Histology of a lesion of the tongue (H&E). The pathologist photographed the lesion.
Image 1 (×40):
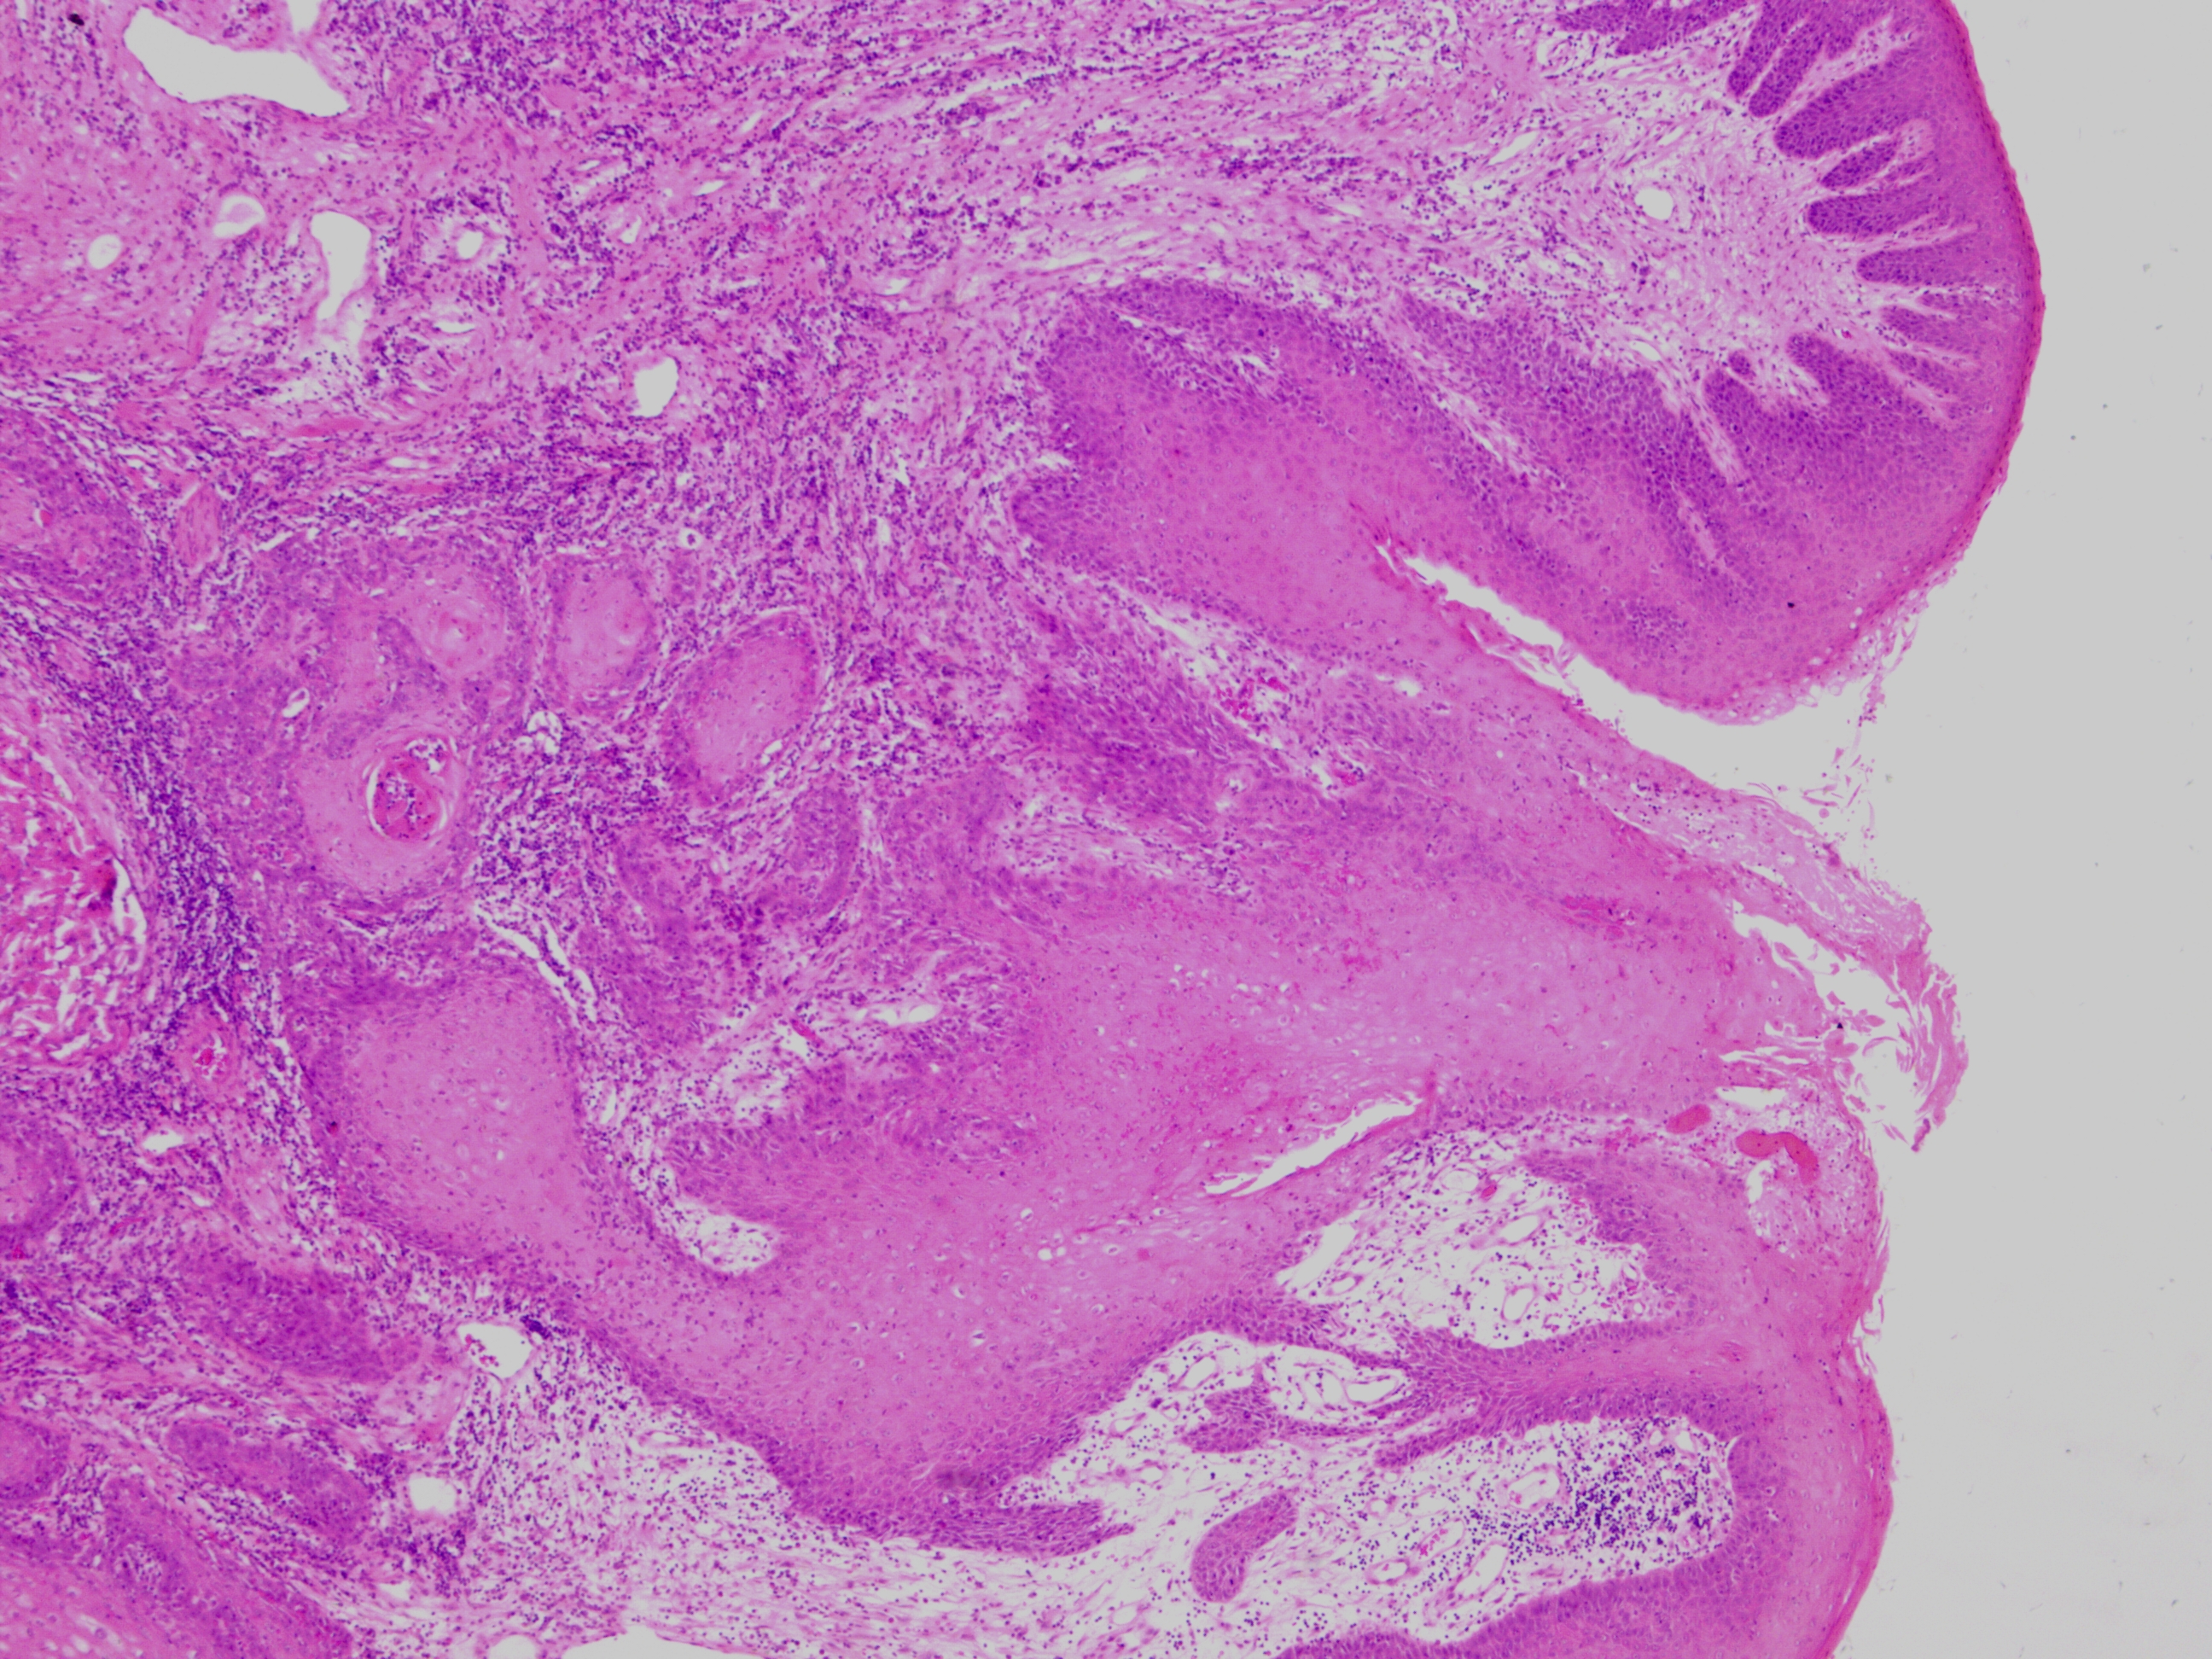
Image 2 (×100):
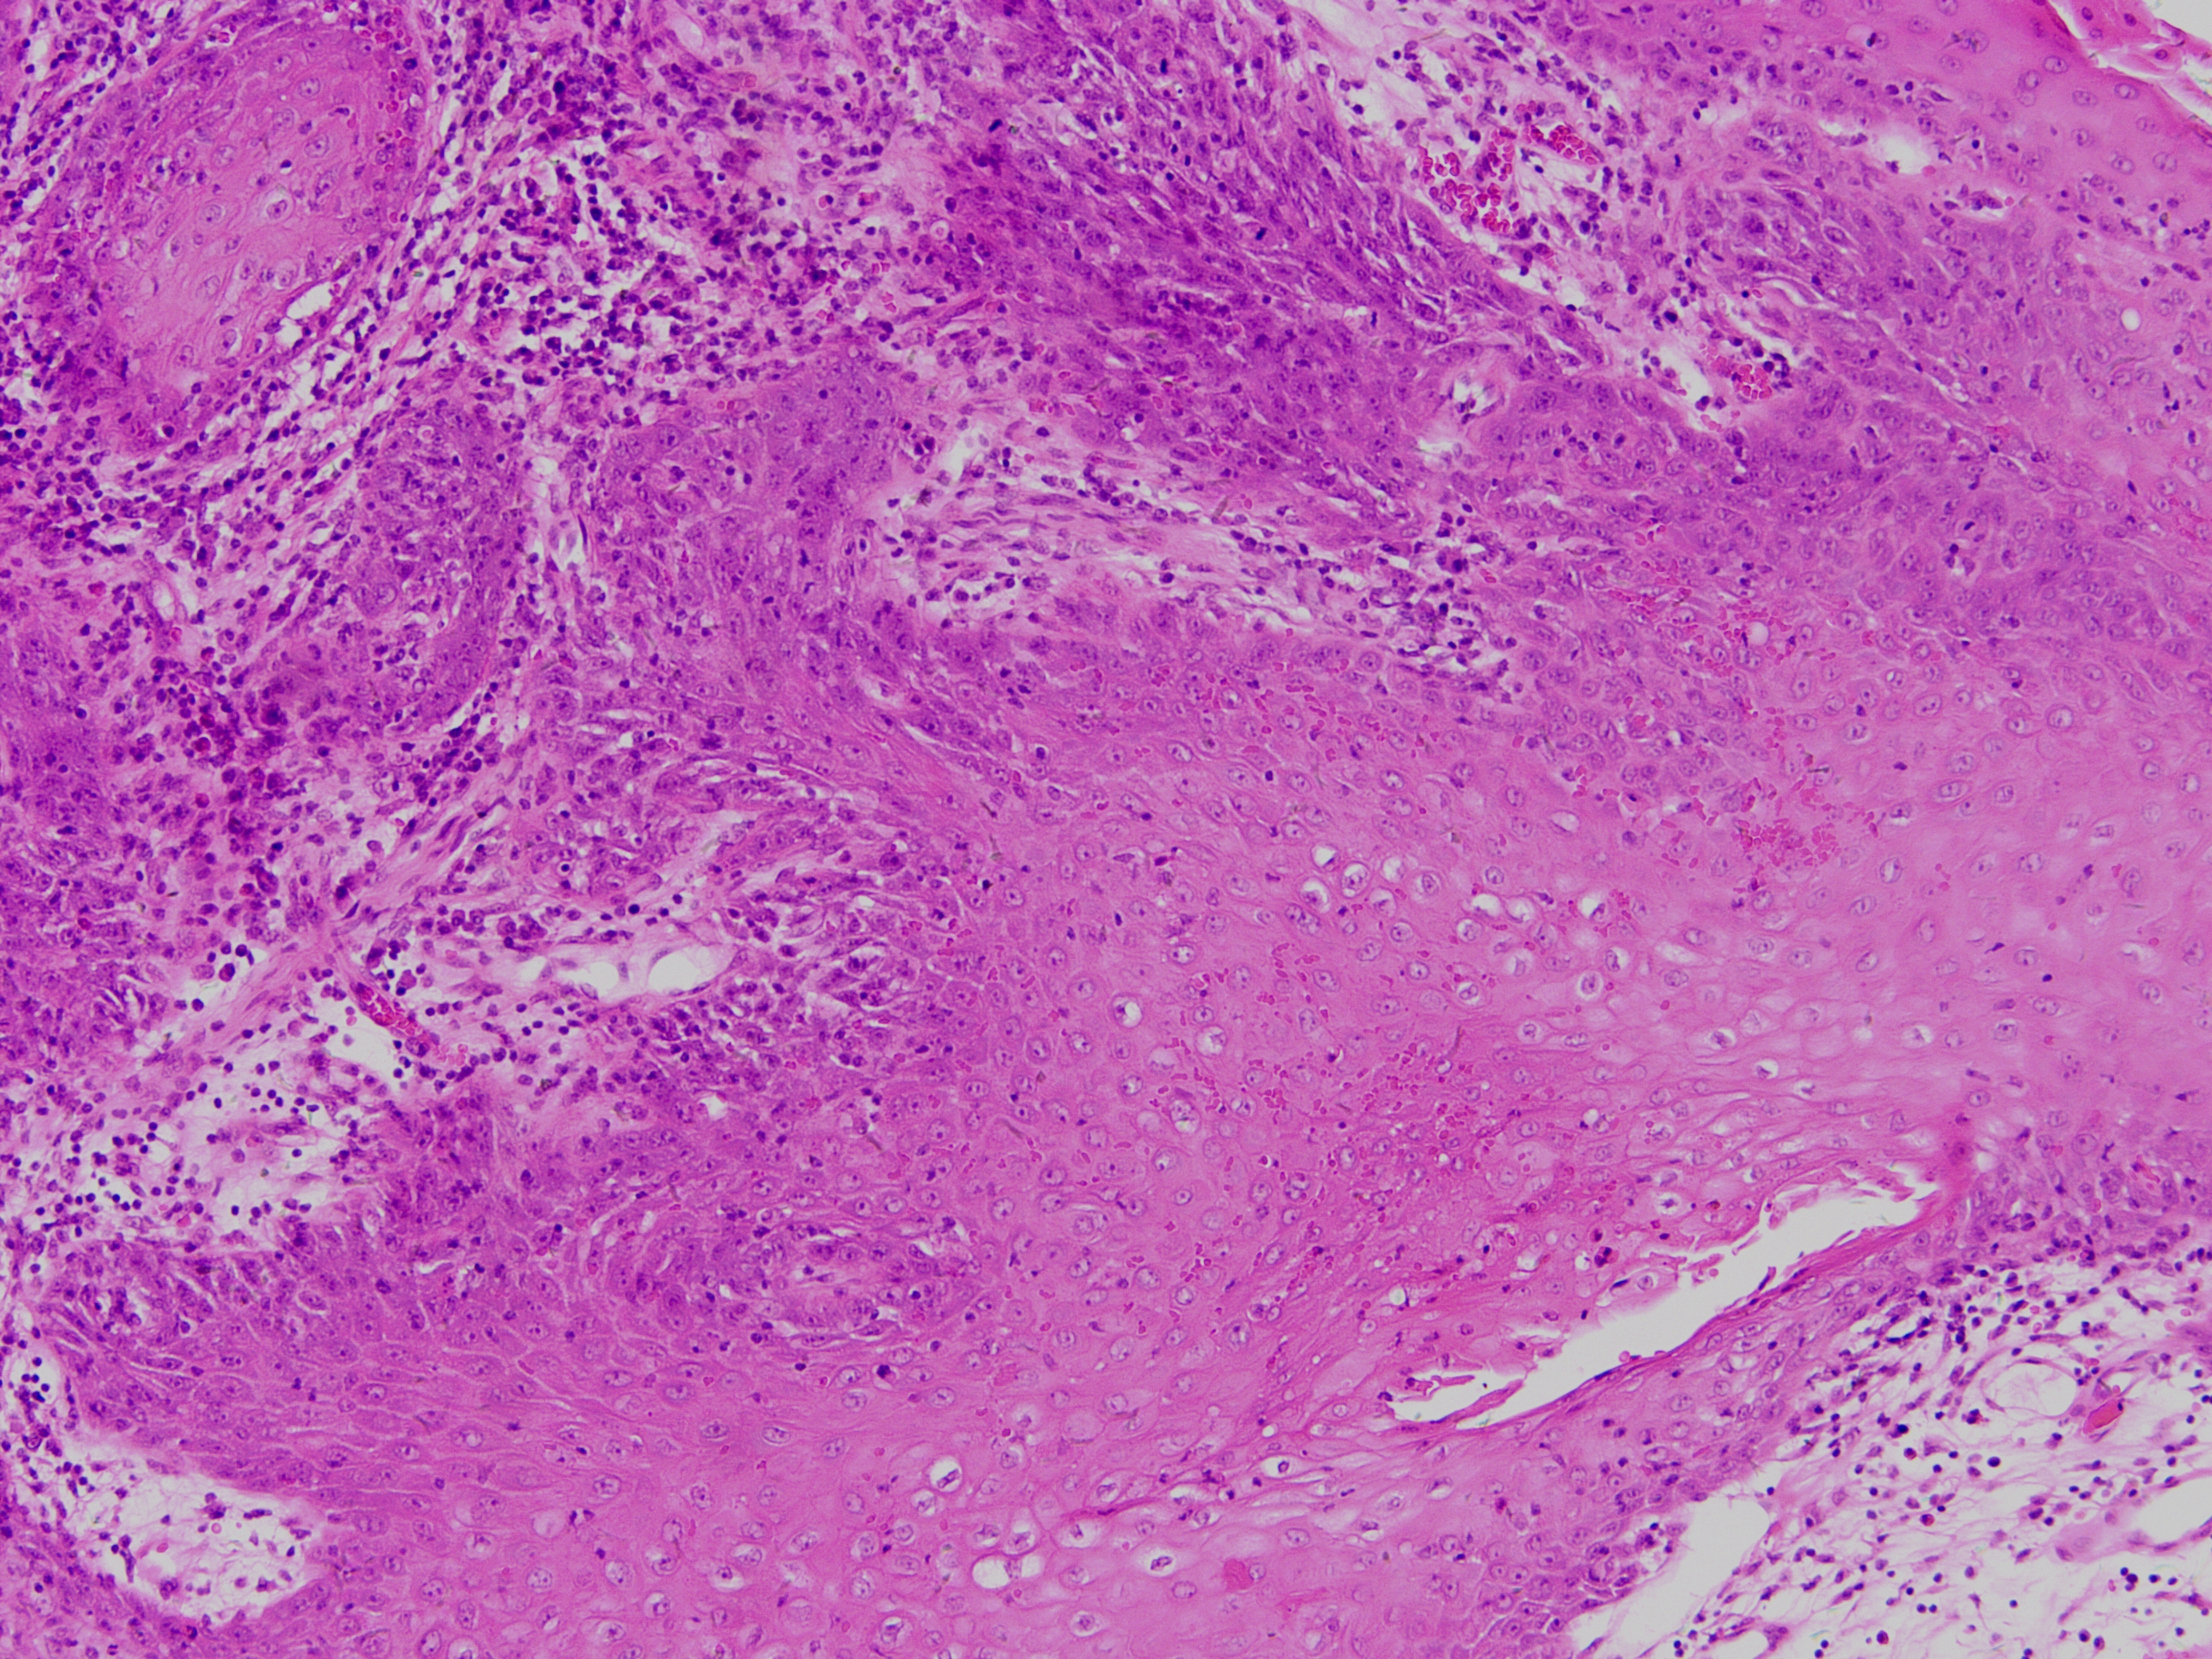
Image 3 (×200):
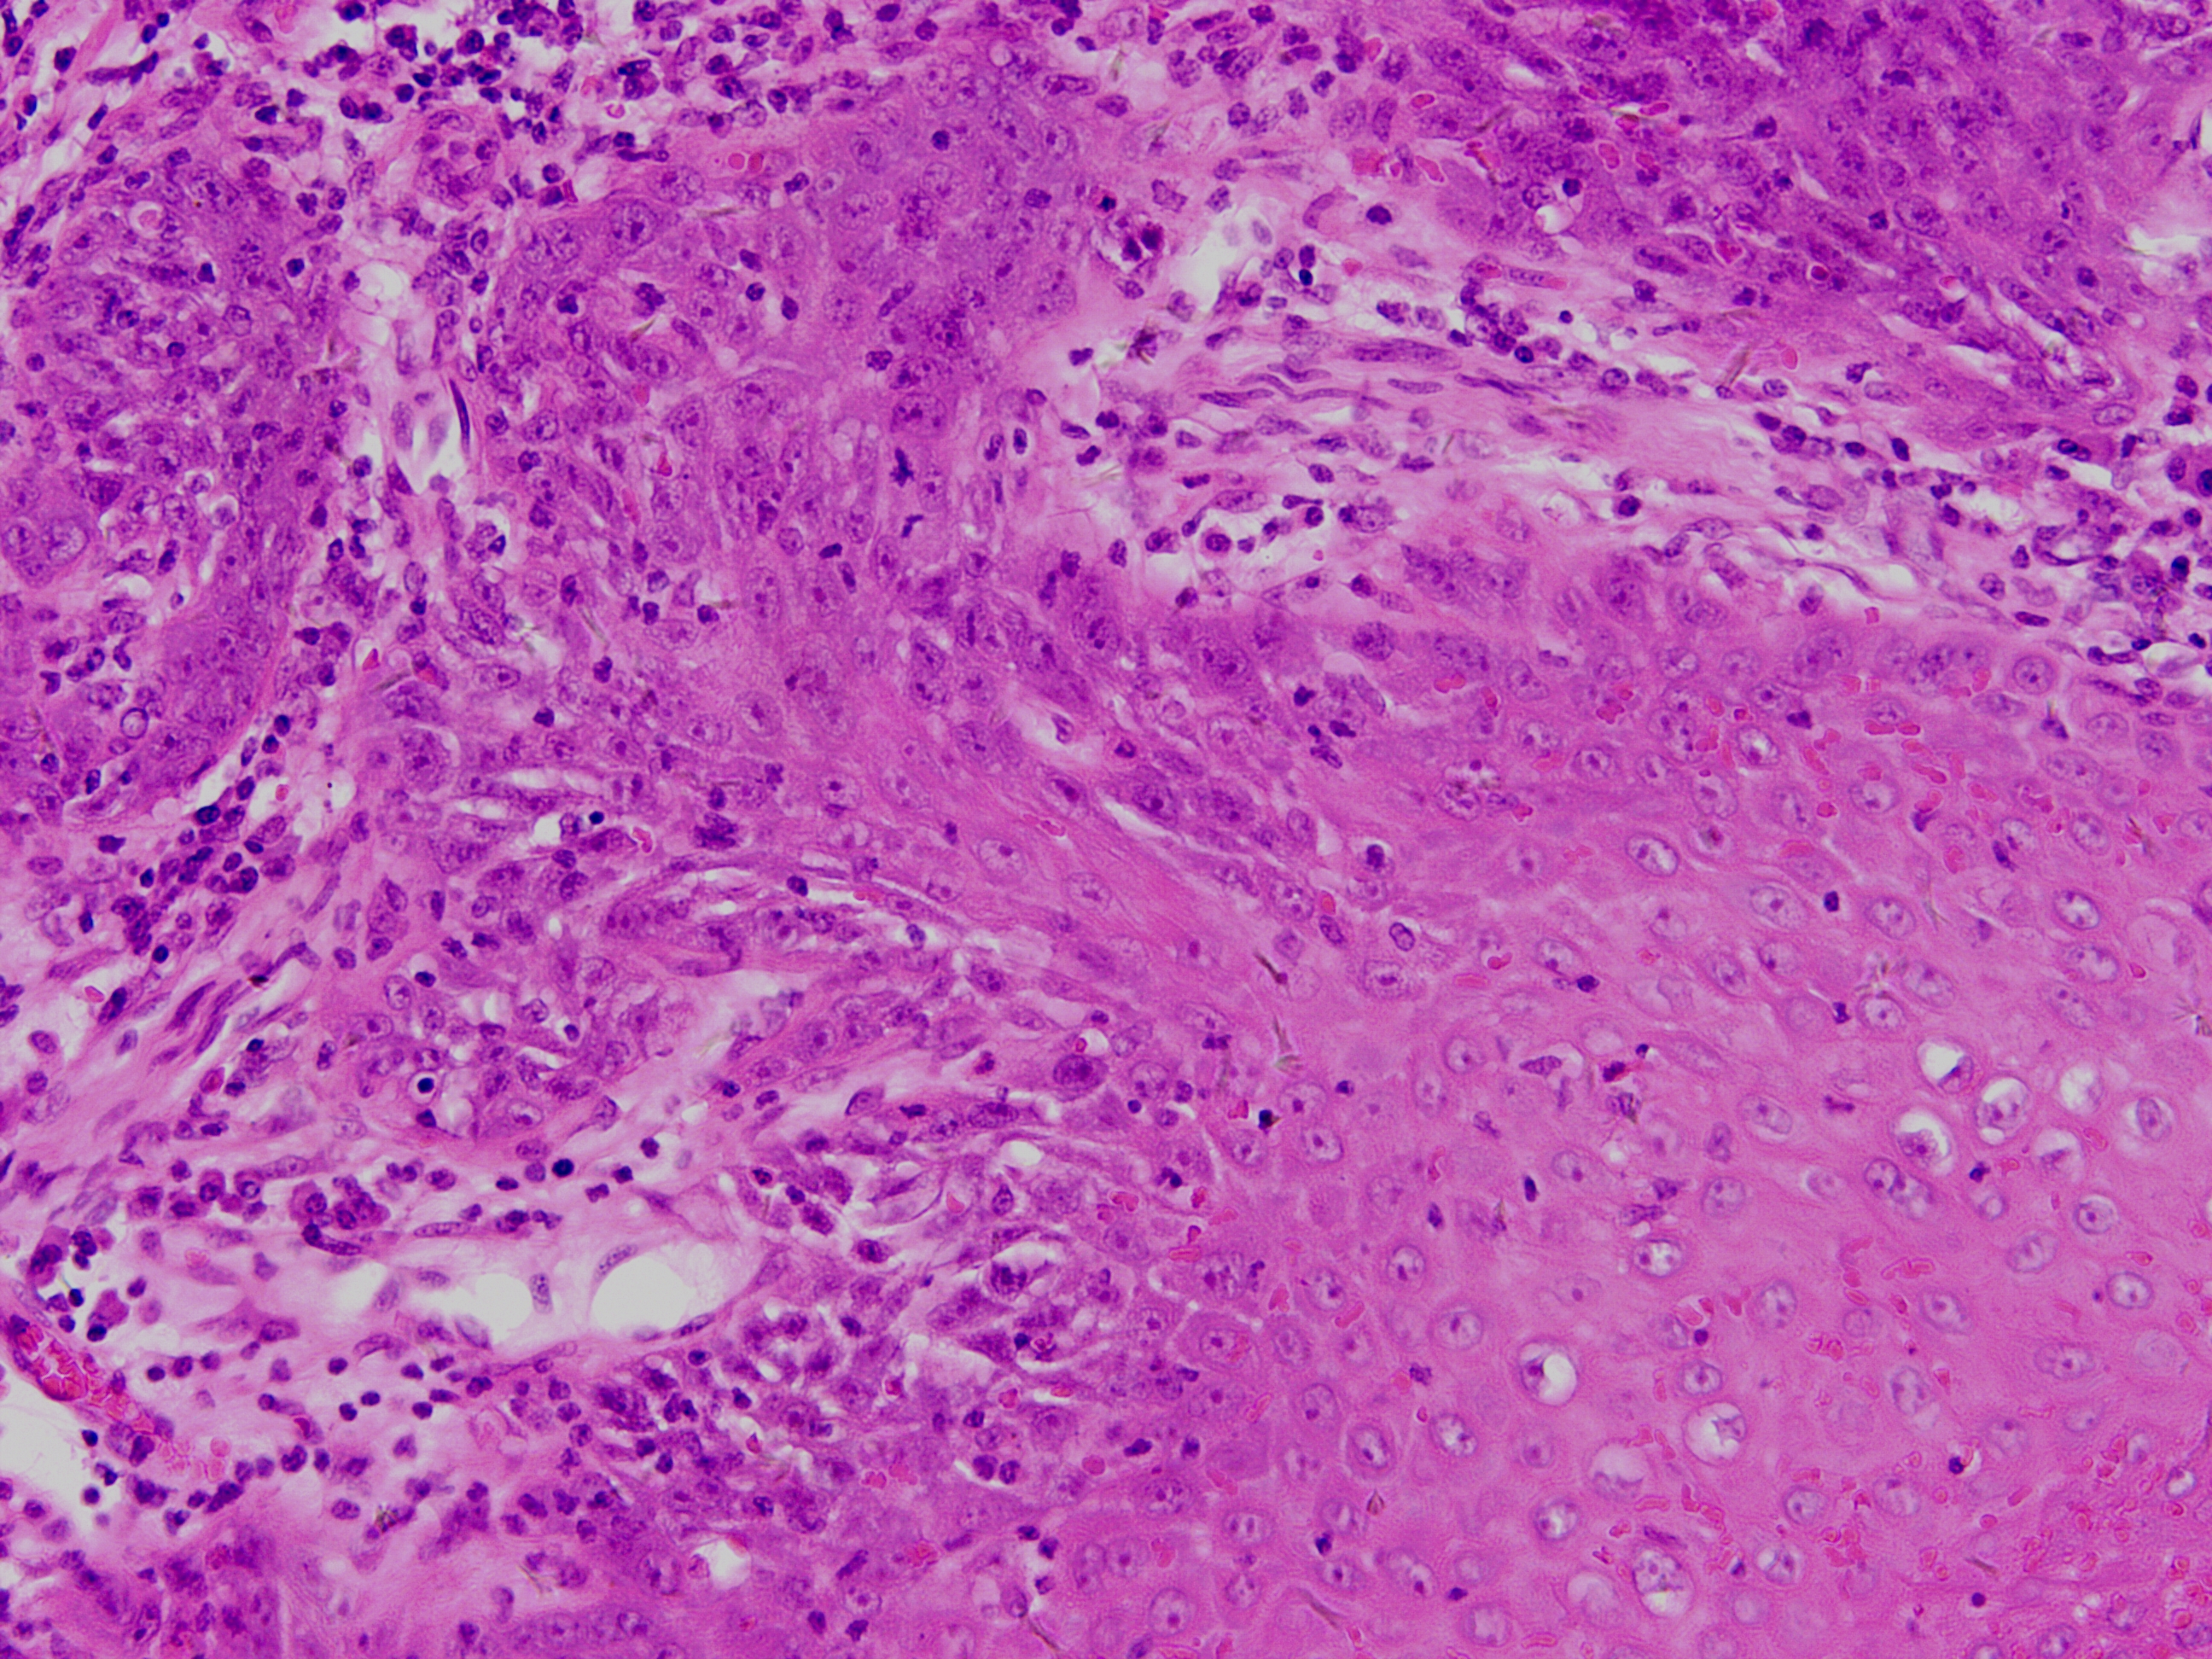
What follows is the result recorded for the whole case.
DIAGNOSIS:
Well differentiated oral squamous cell carcinoma.